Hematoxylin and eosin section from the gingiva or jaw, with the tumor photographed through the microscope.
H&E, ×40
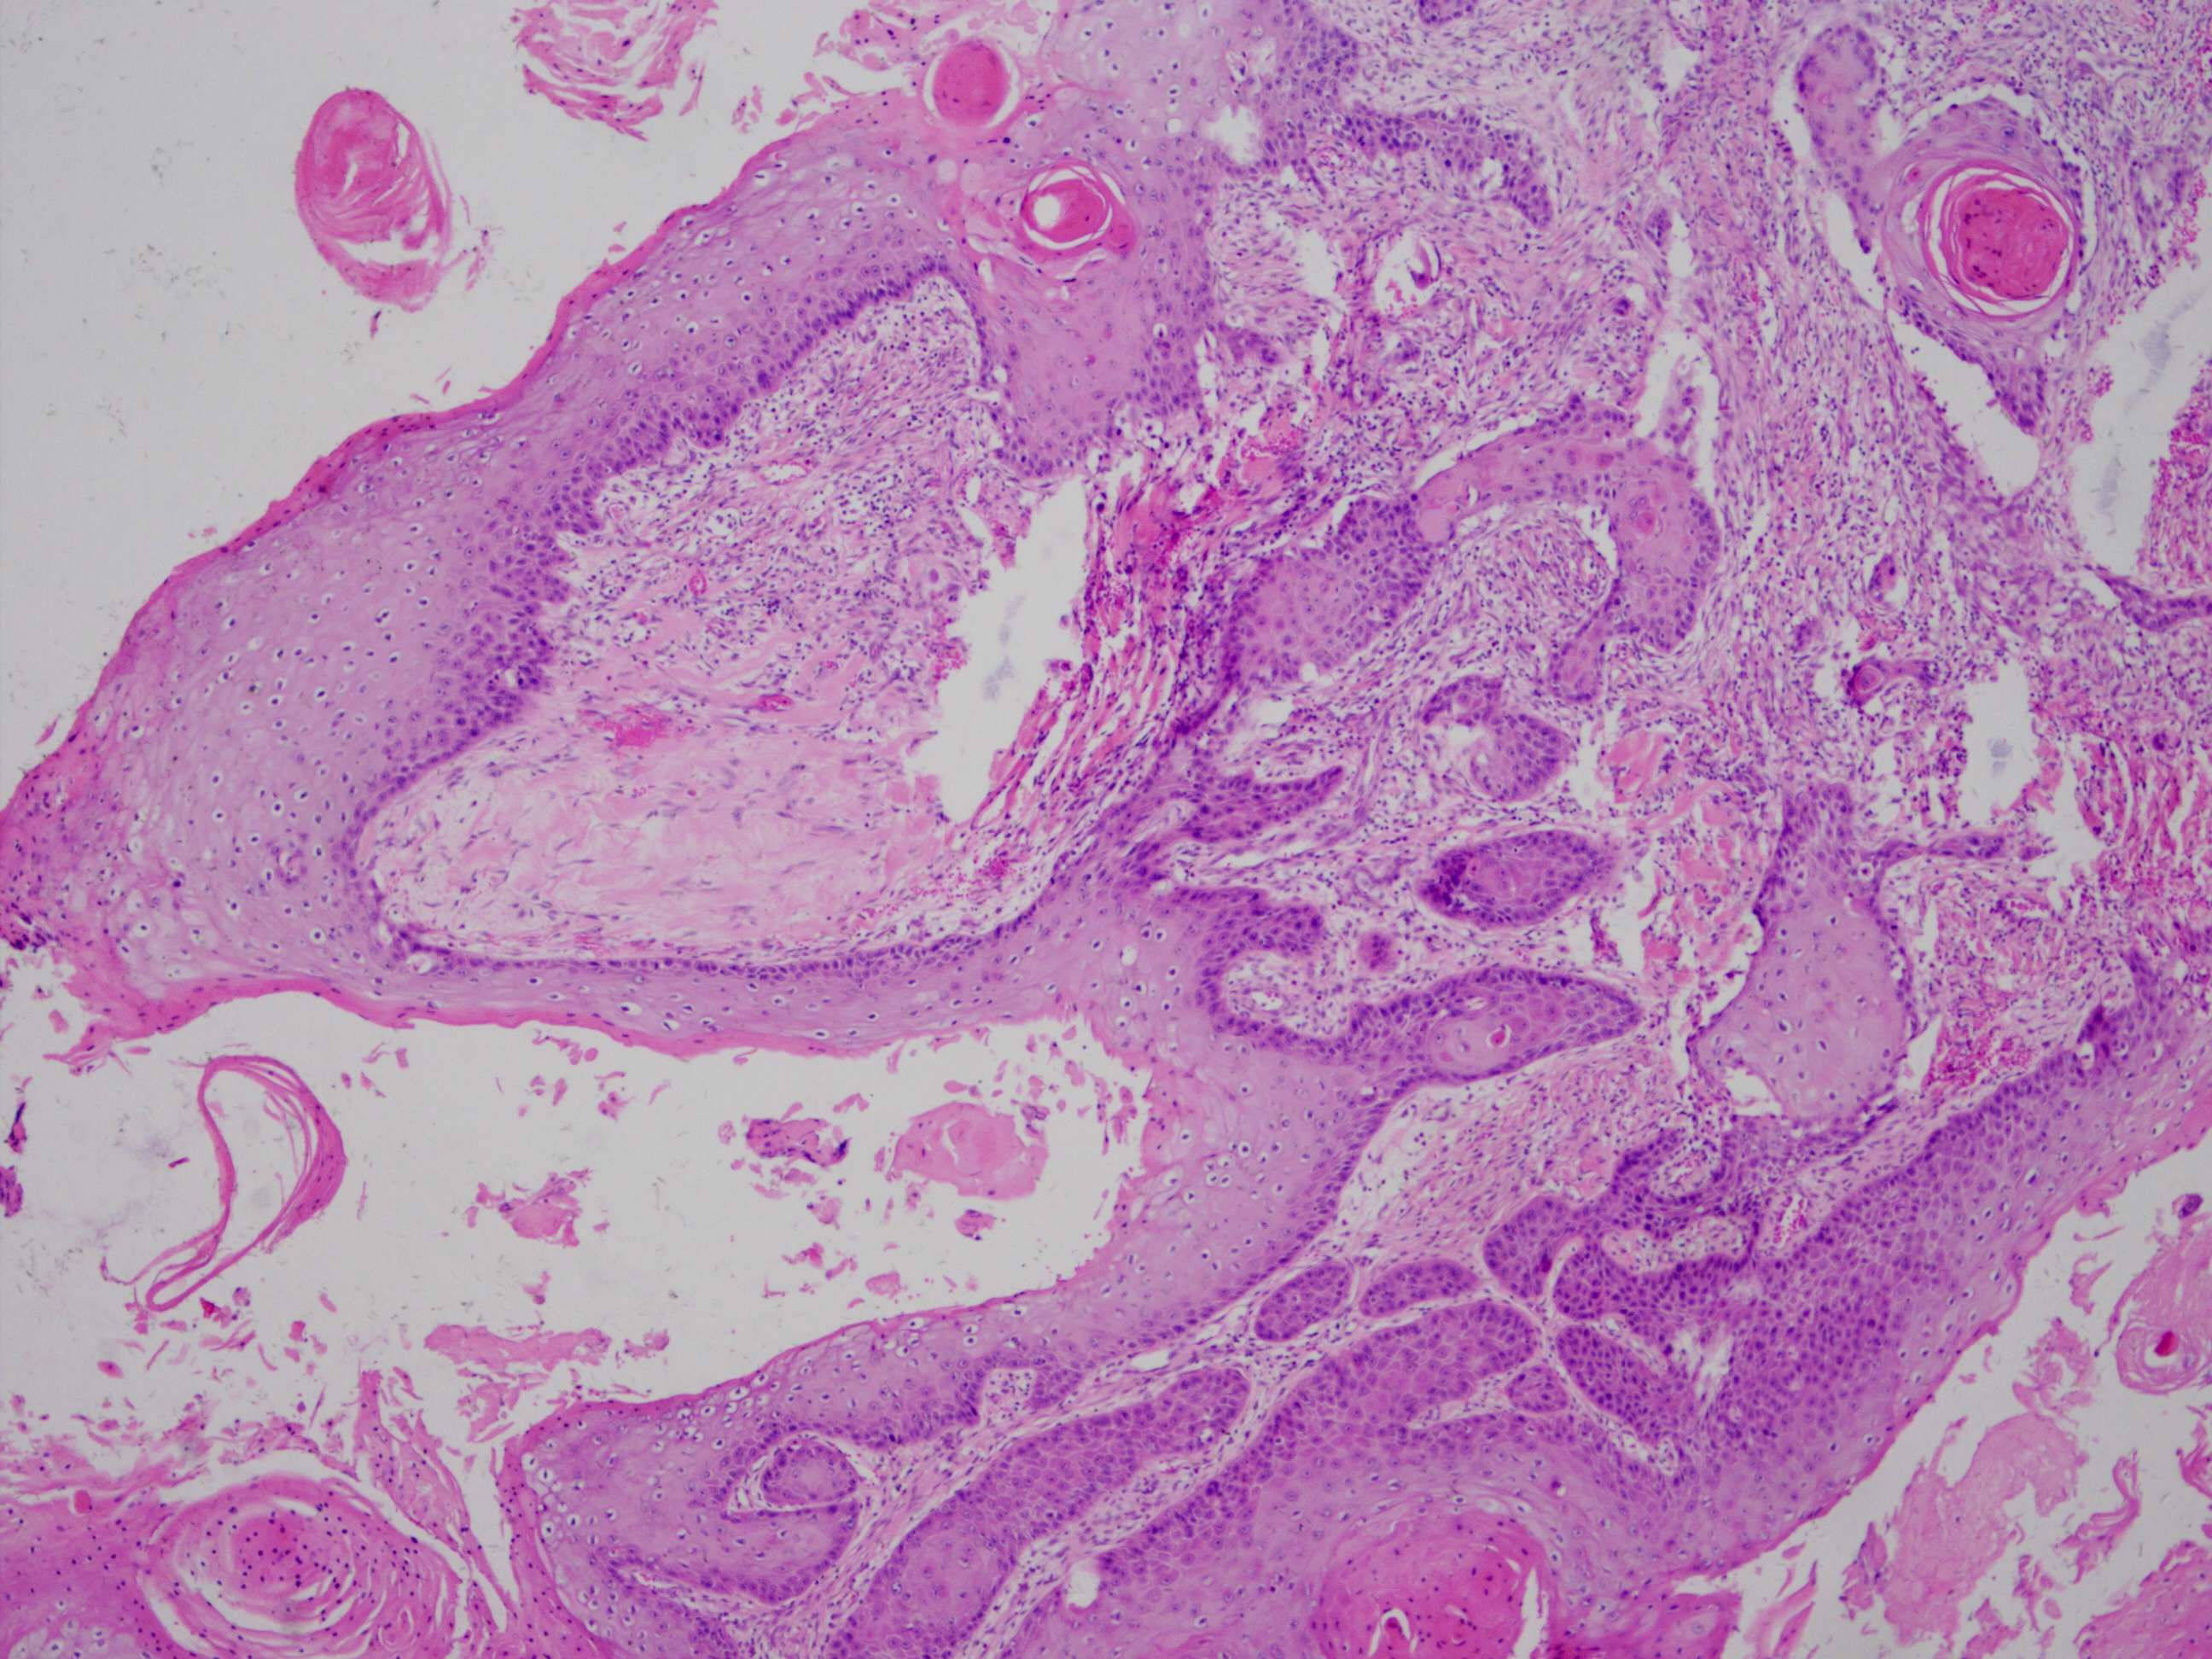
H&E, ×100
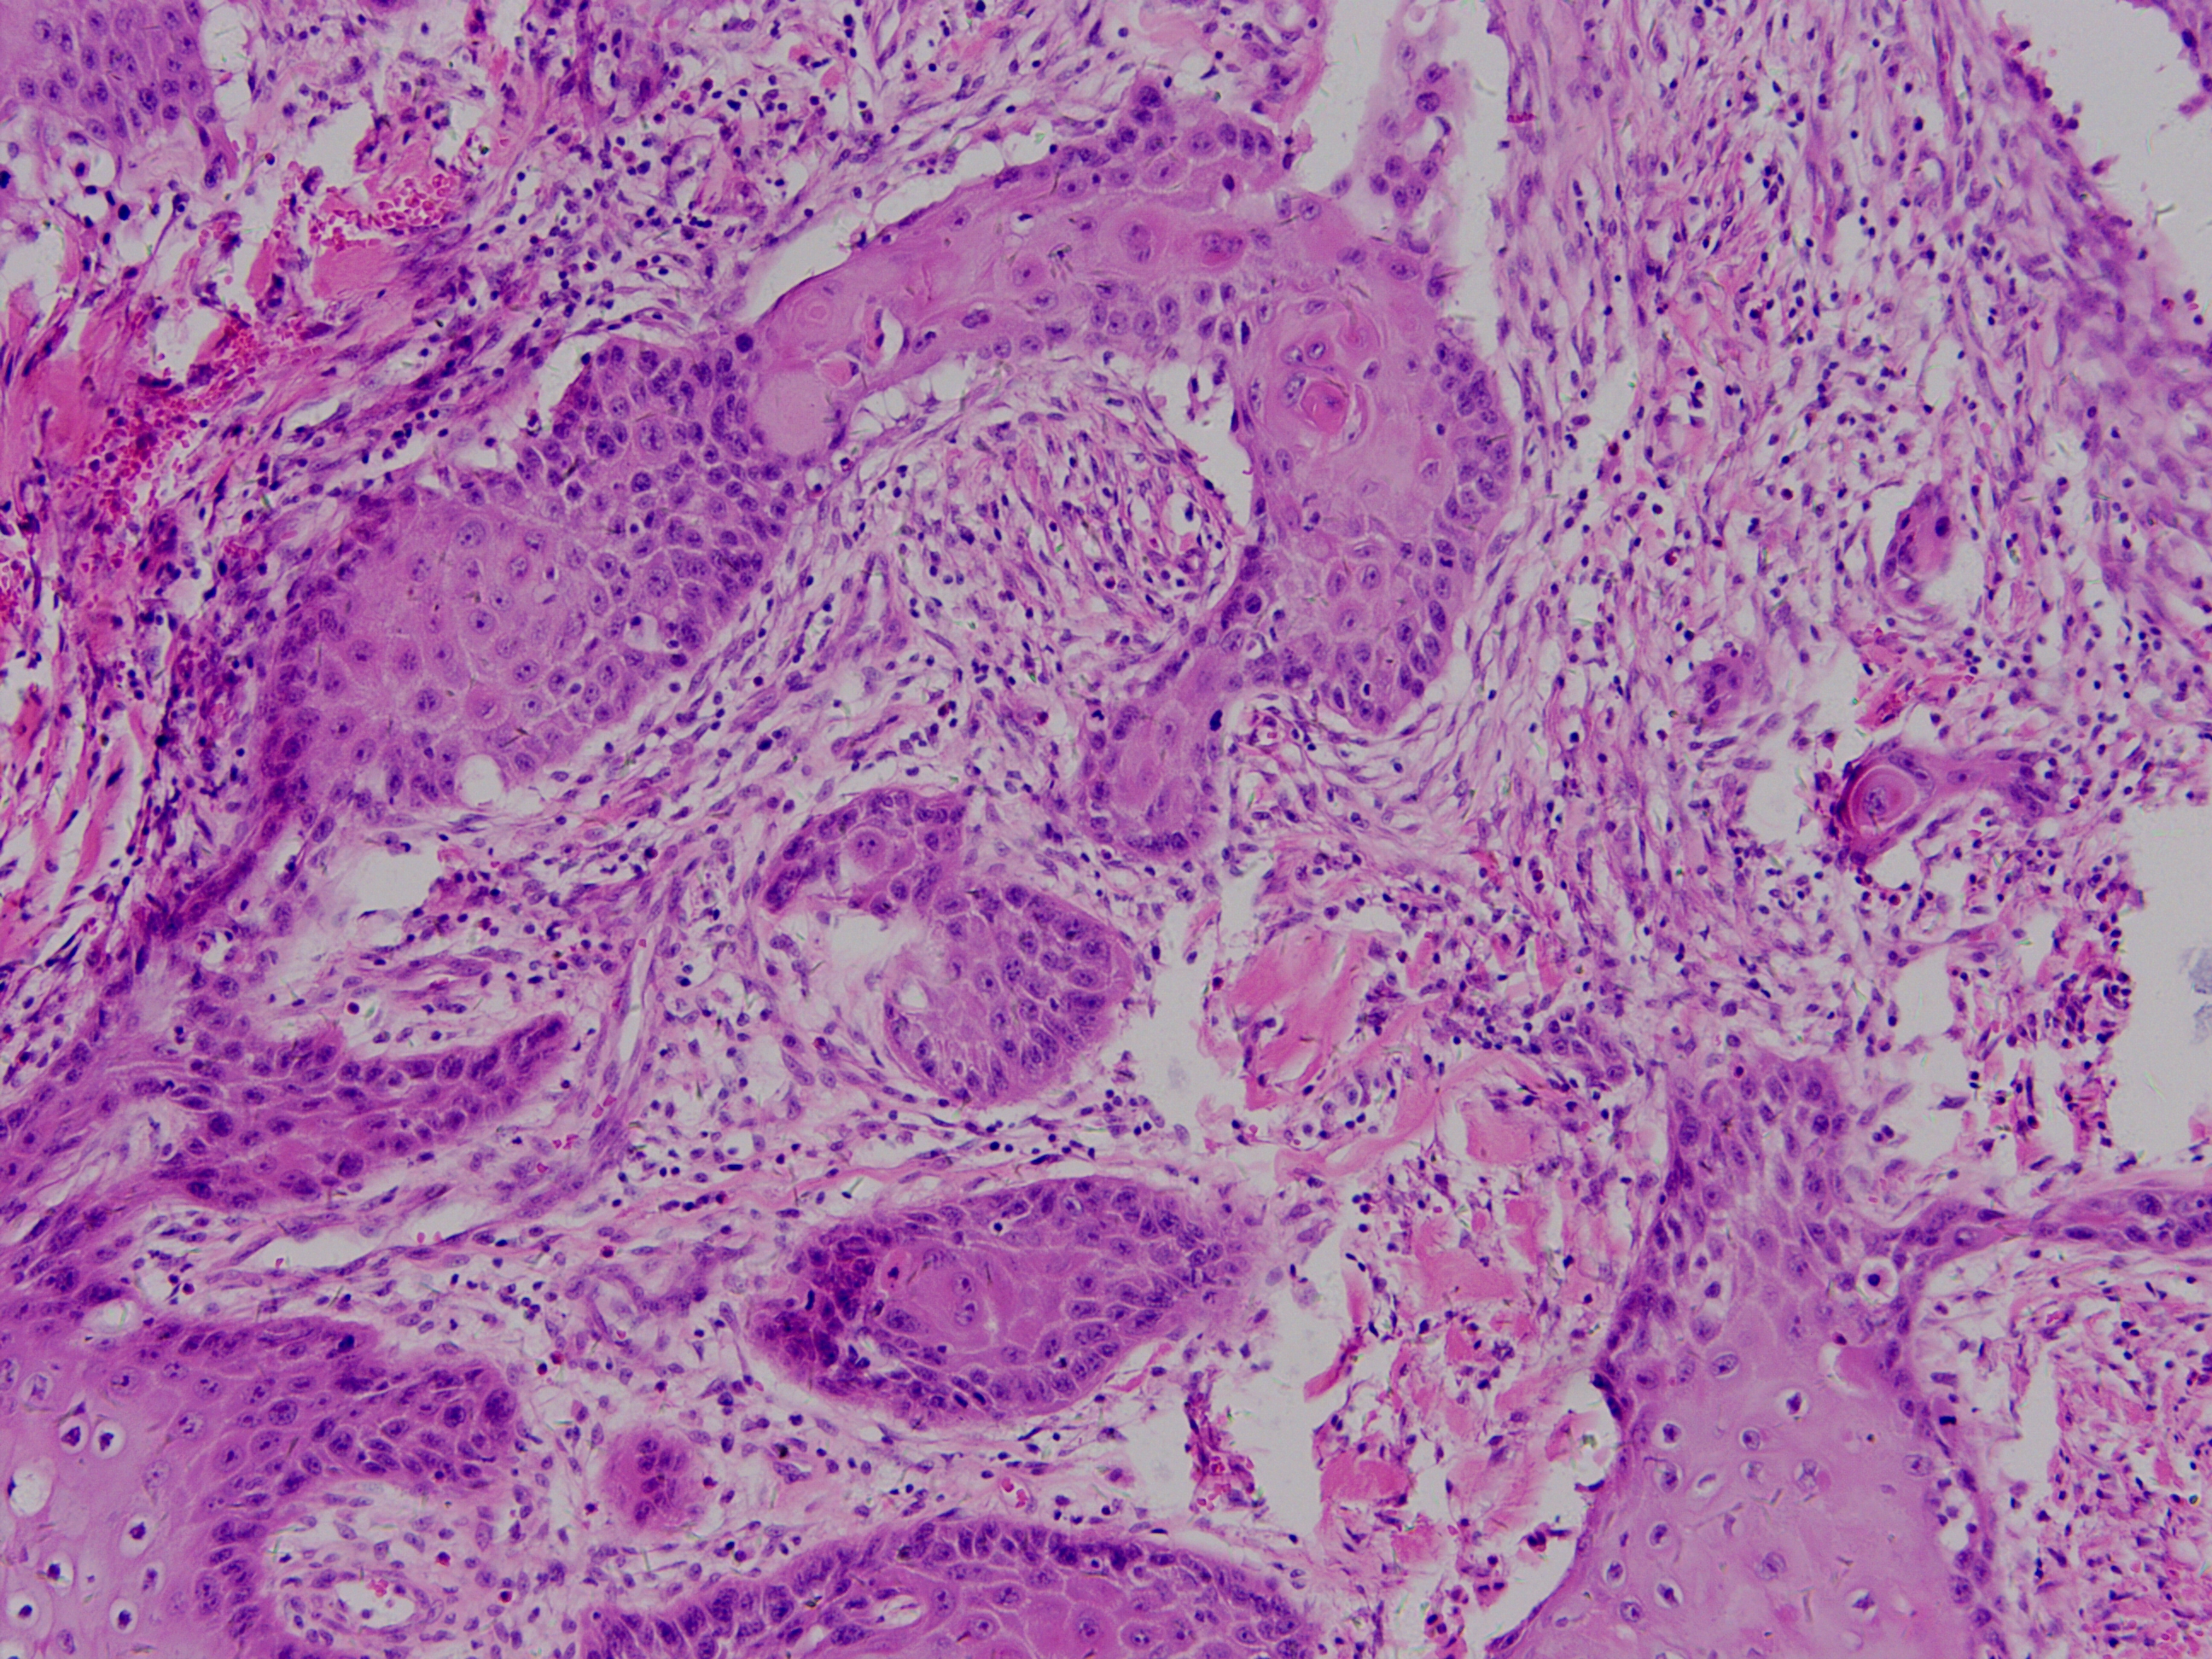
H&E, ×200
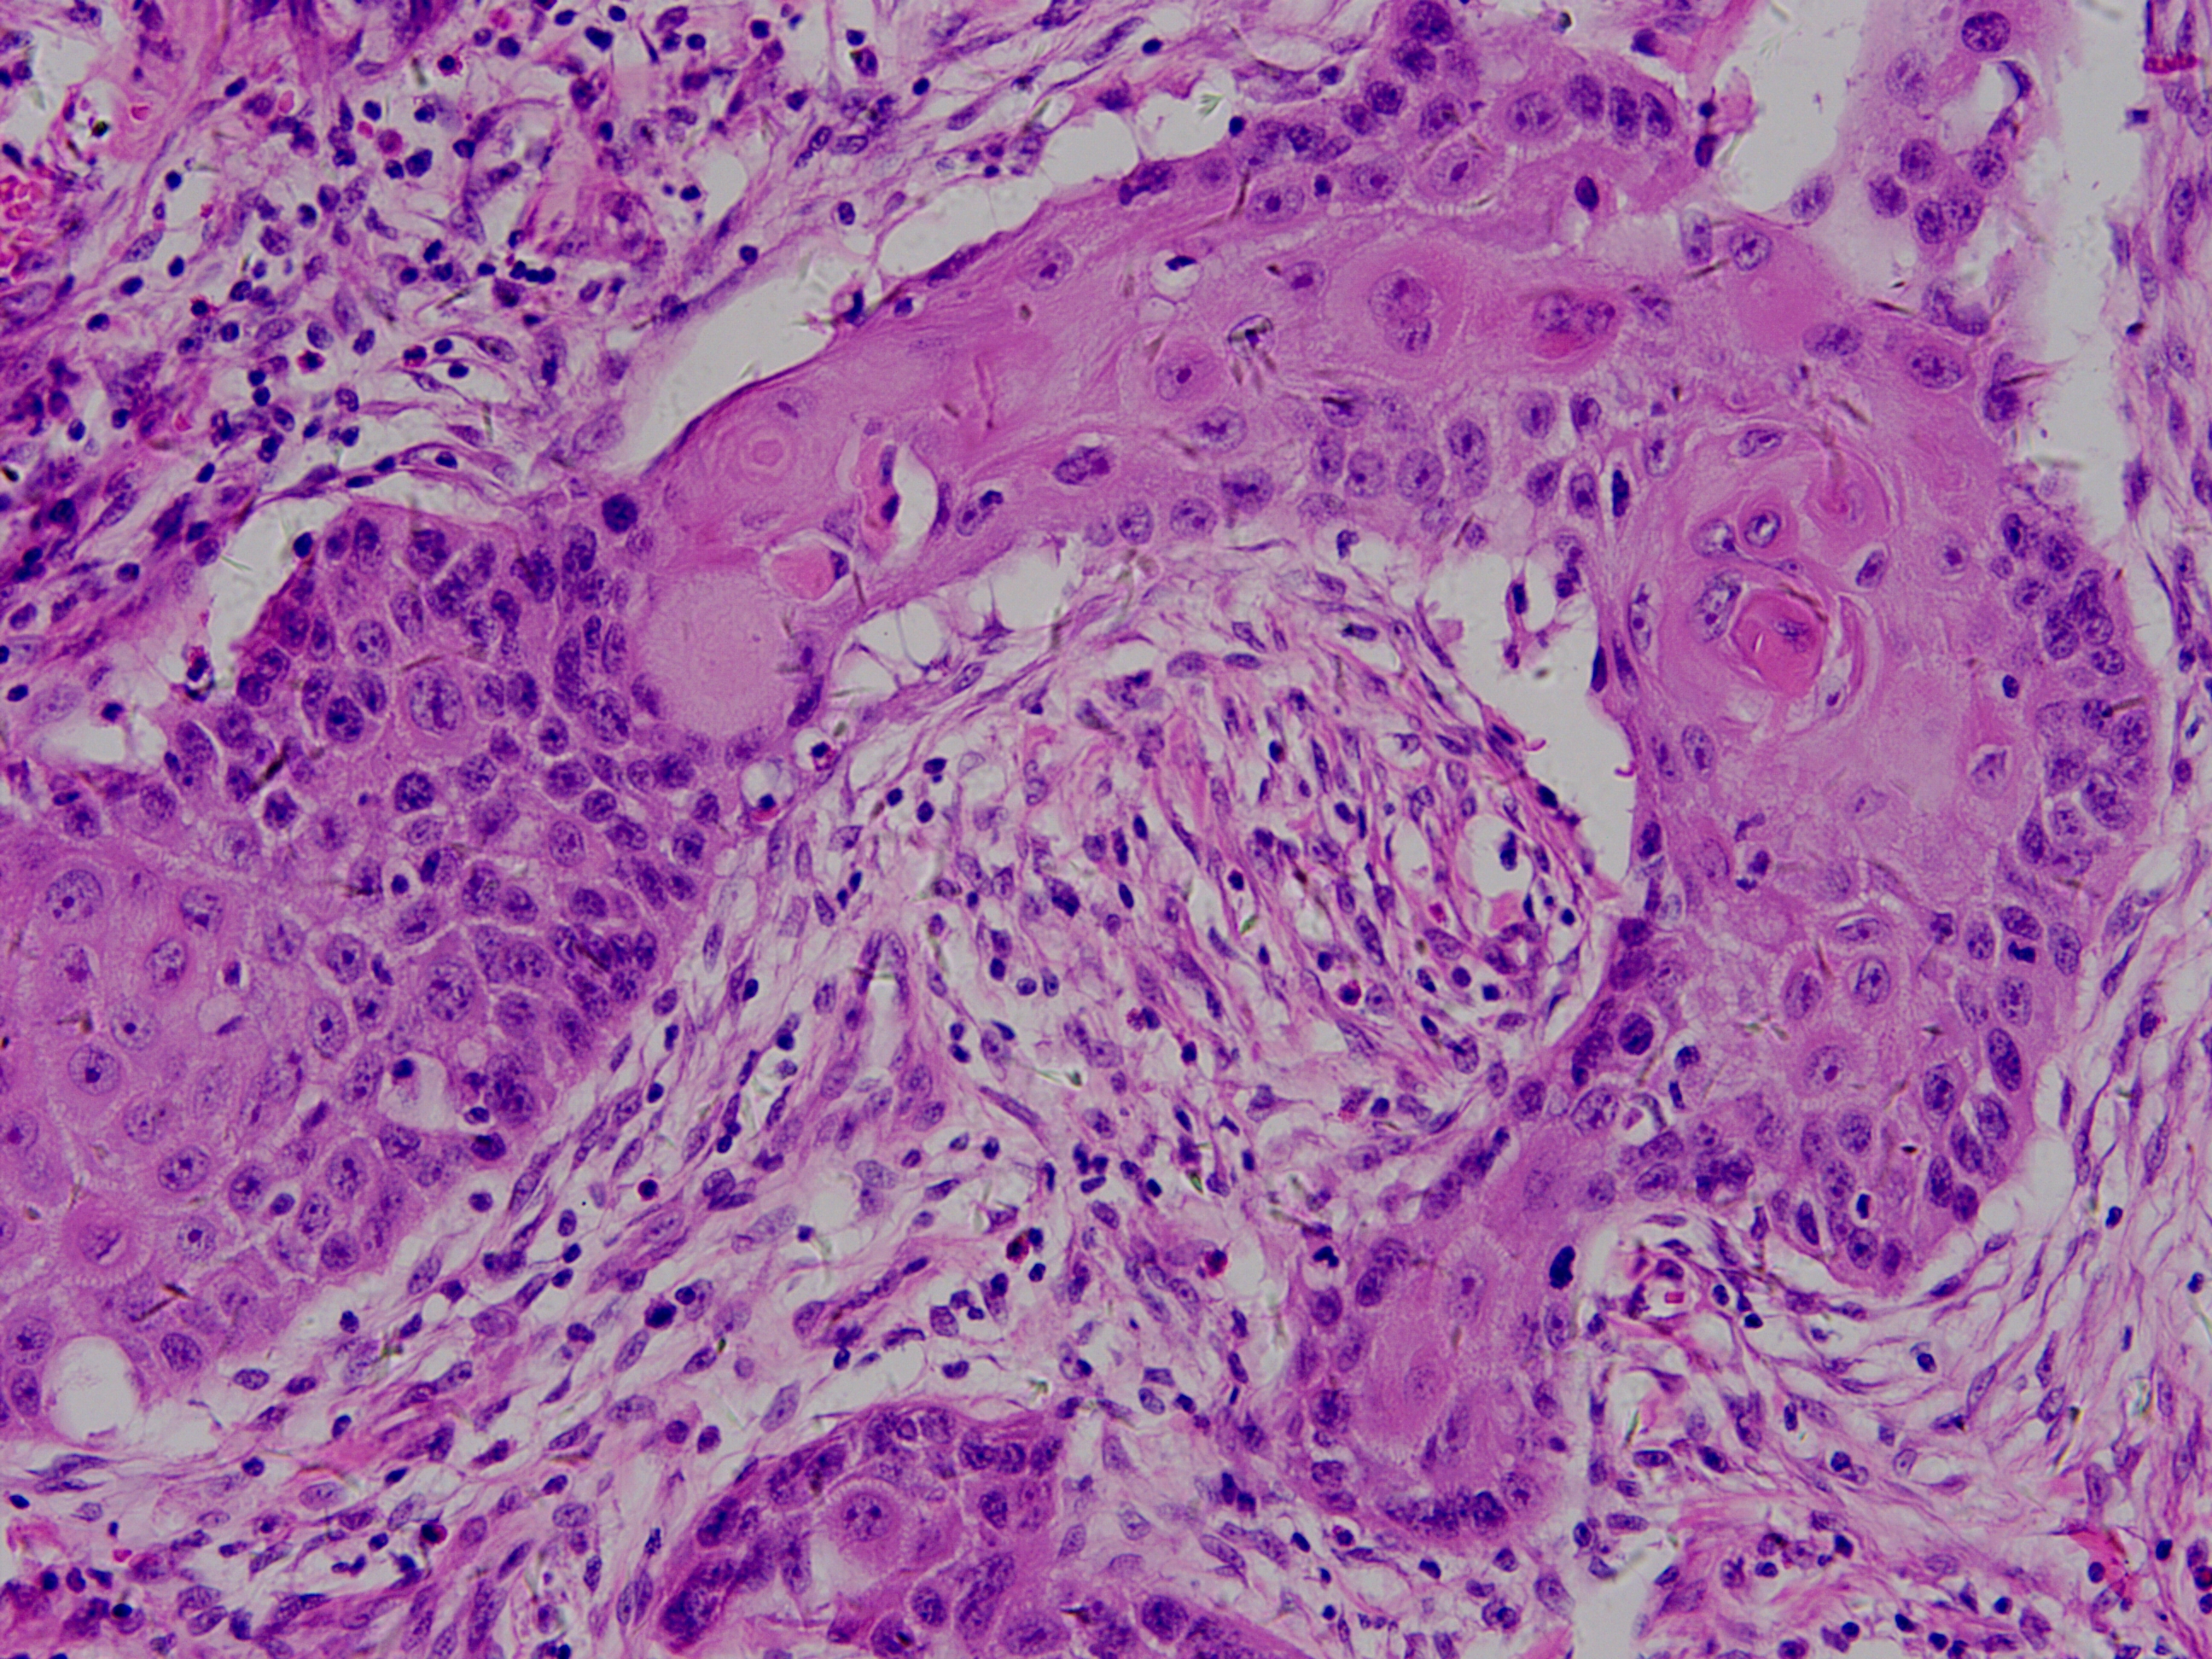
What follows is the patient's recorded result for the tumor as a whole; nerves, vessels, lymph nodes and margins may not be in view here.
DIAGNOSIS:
Well differentiated squamous cell carcinoma of the gingiva or jaw.
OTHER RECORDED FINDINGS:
The patient's record lists perineural invasion. The record shows no vascular invasion. The surgical margin was negative.